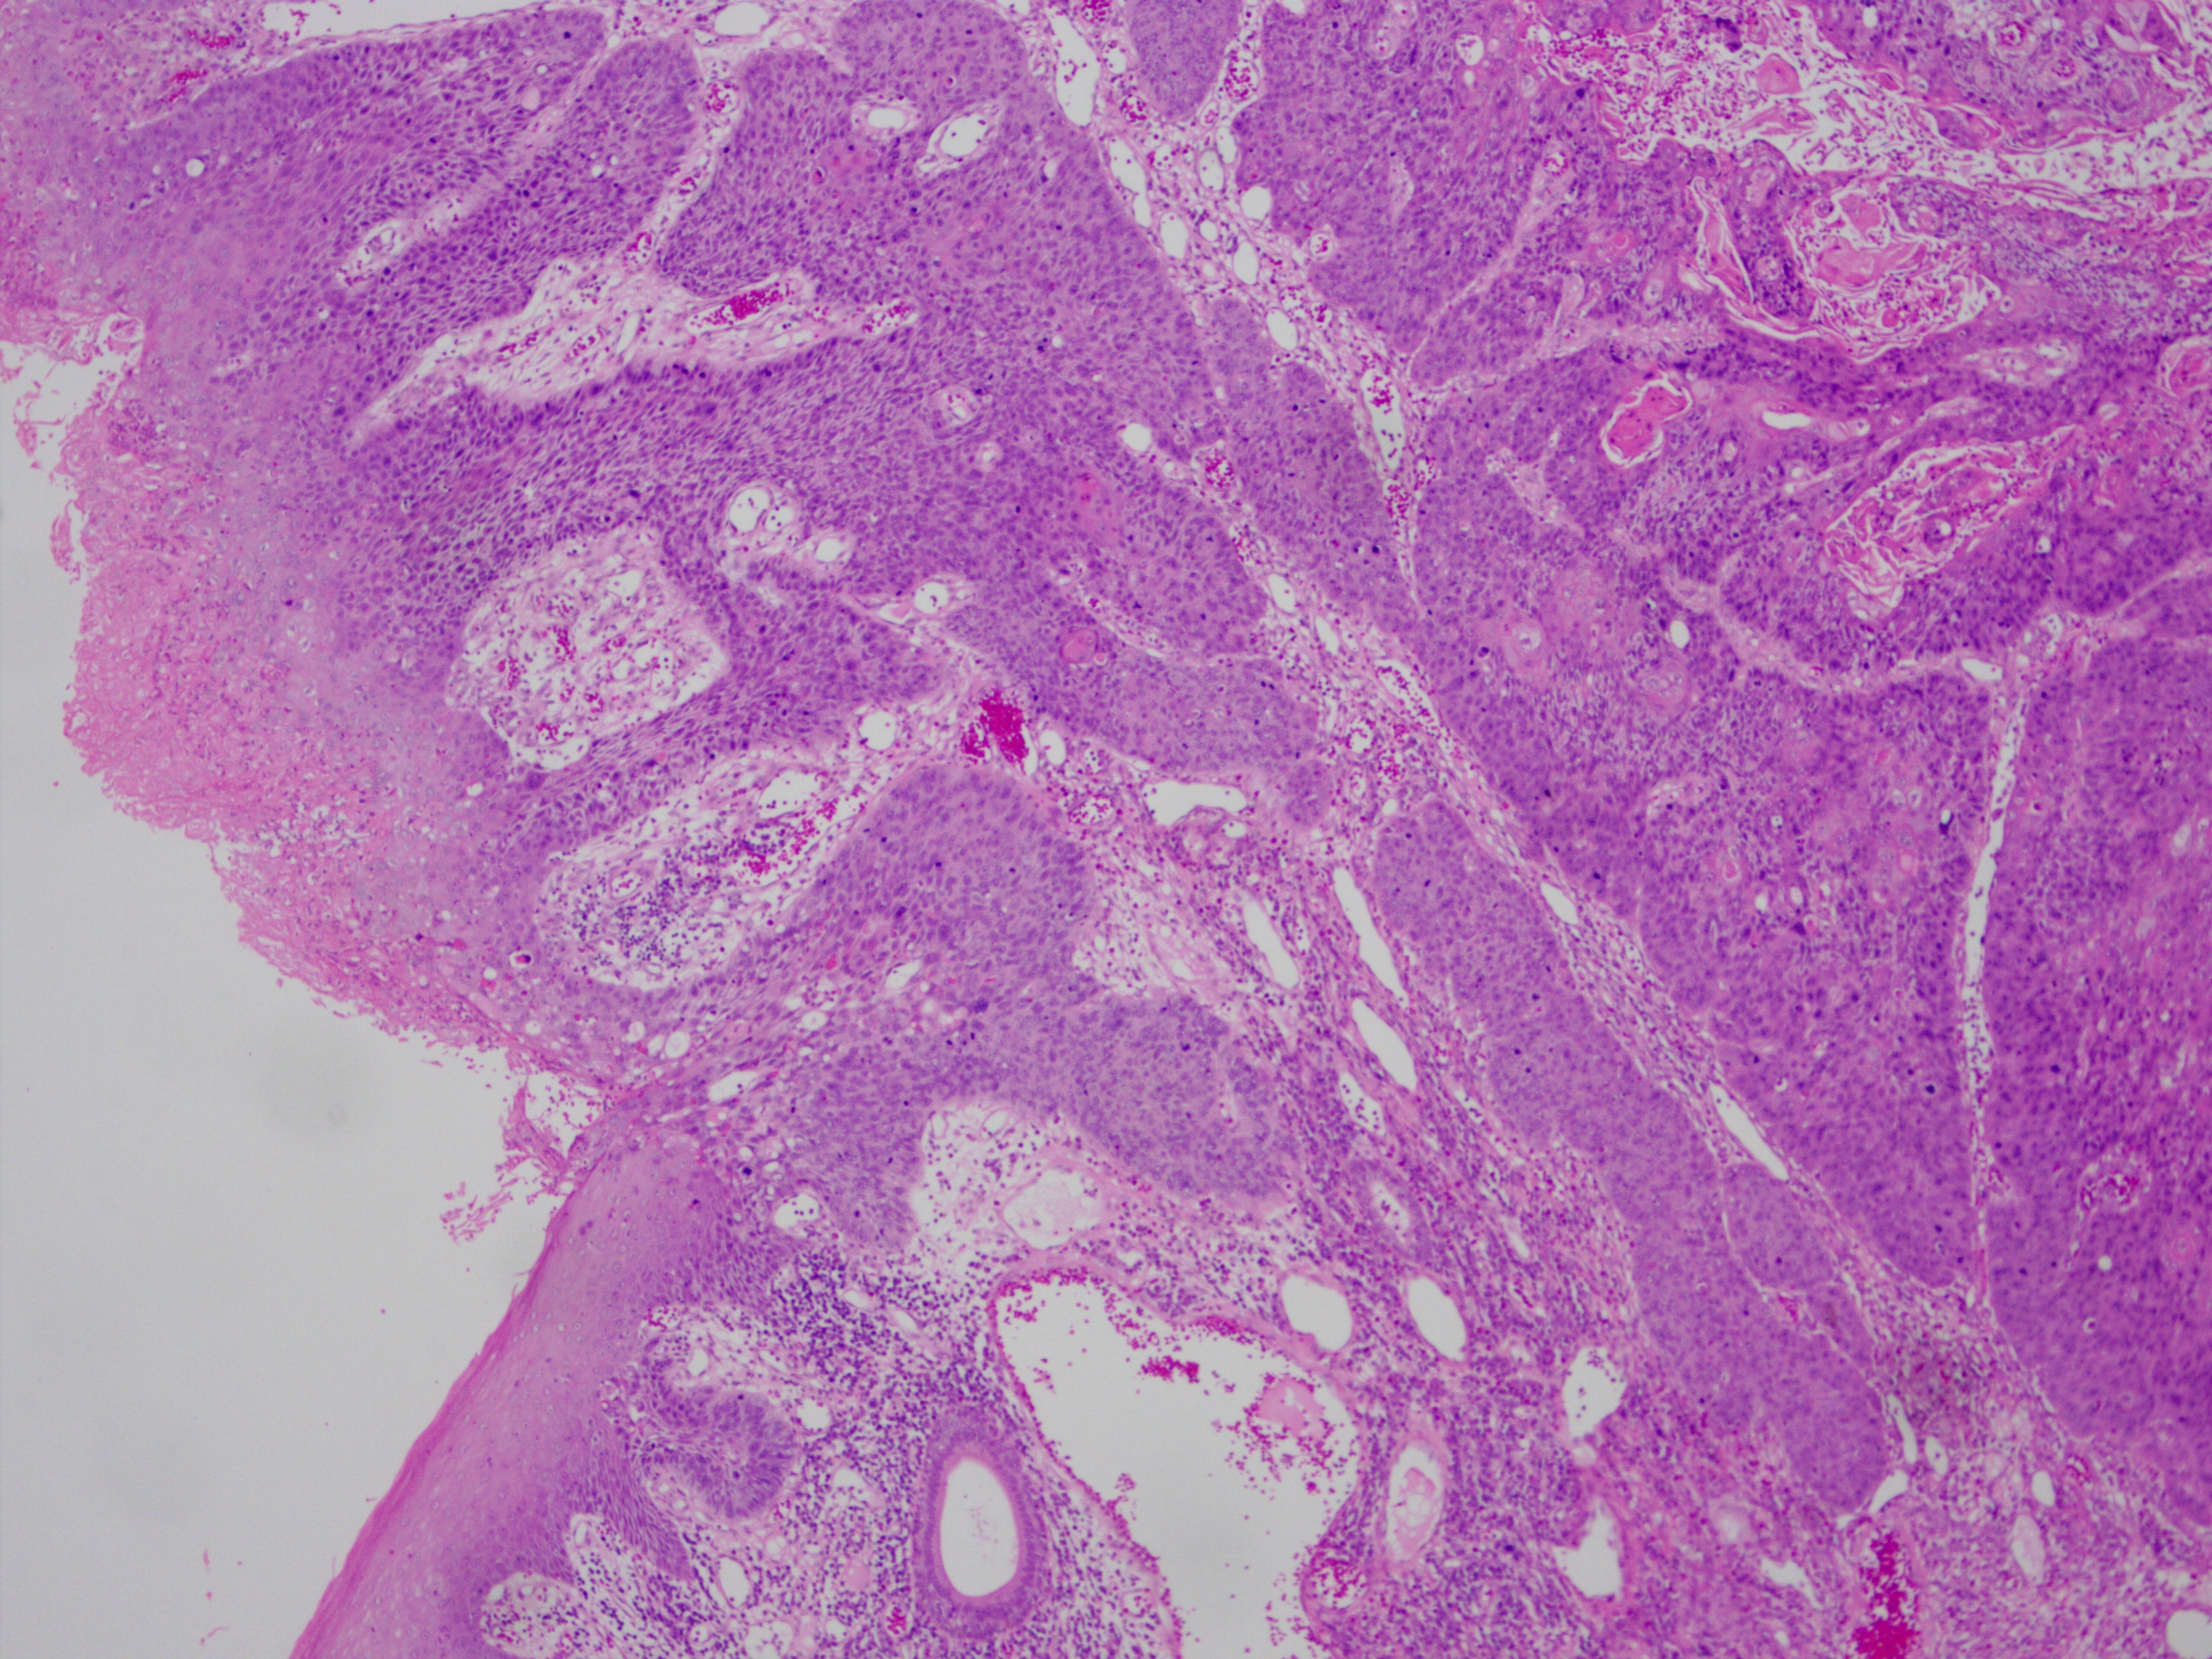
Figure 1. H&E, ×40.
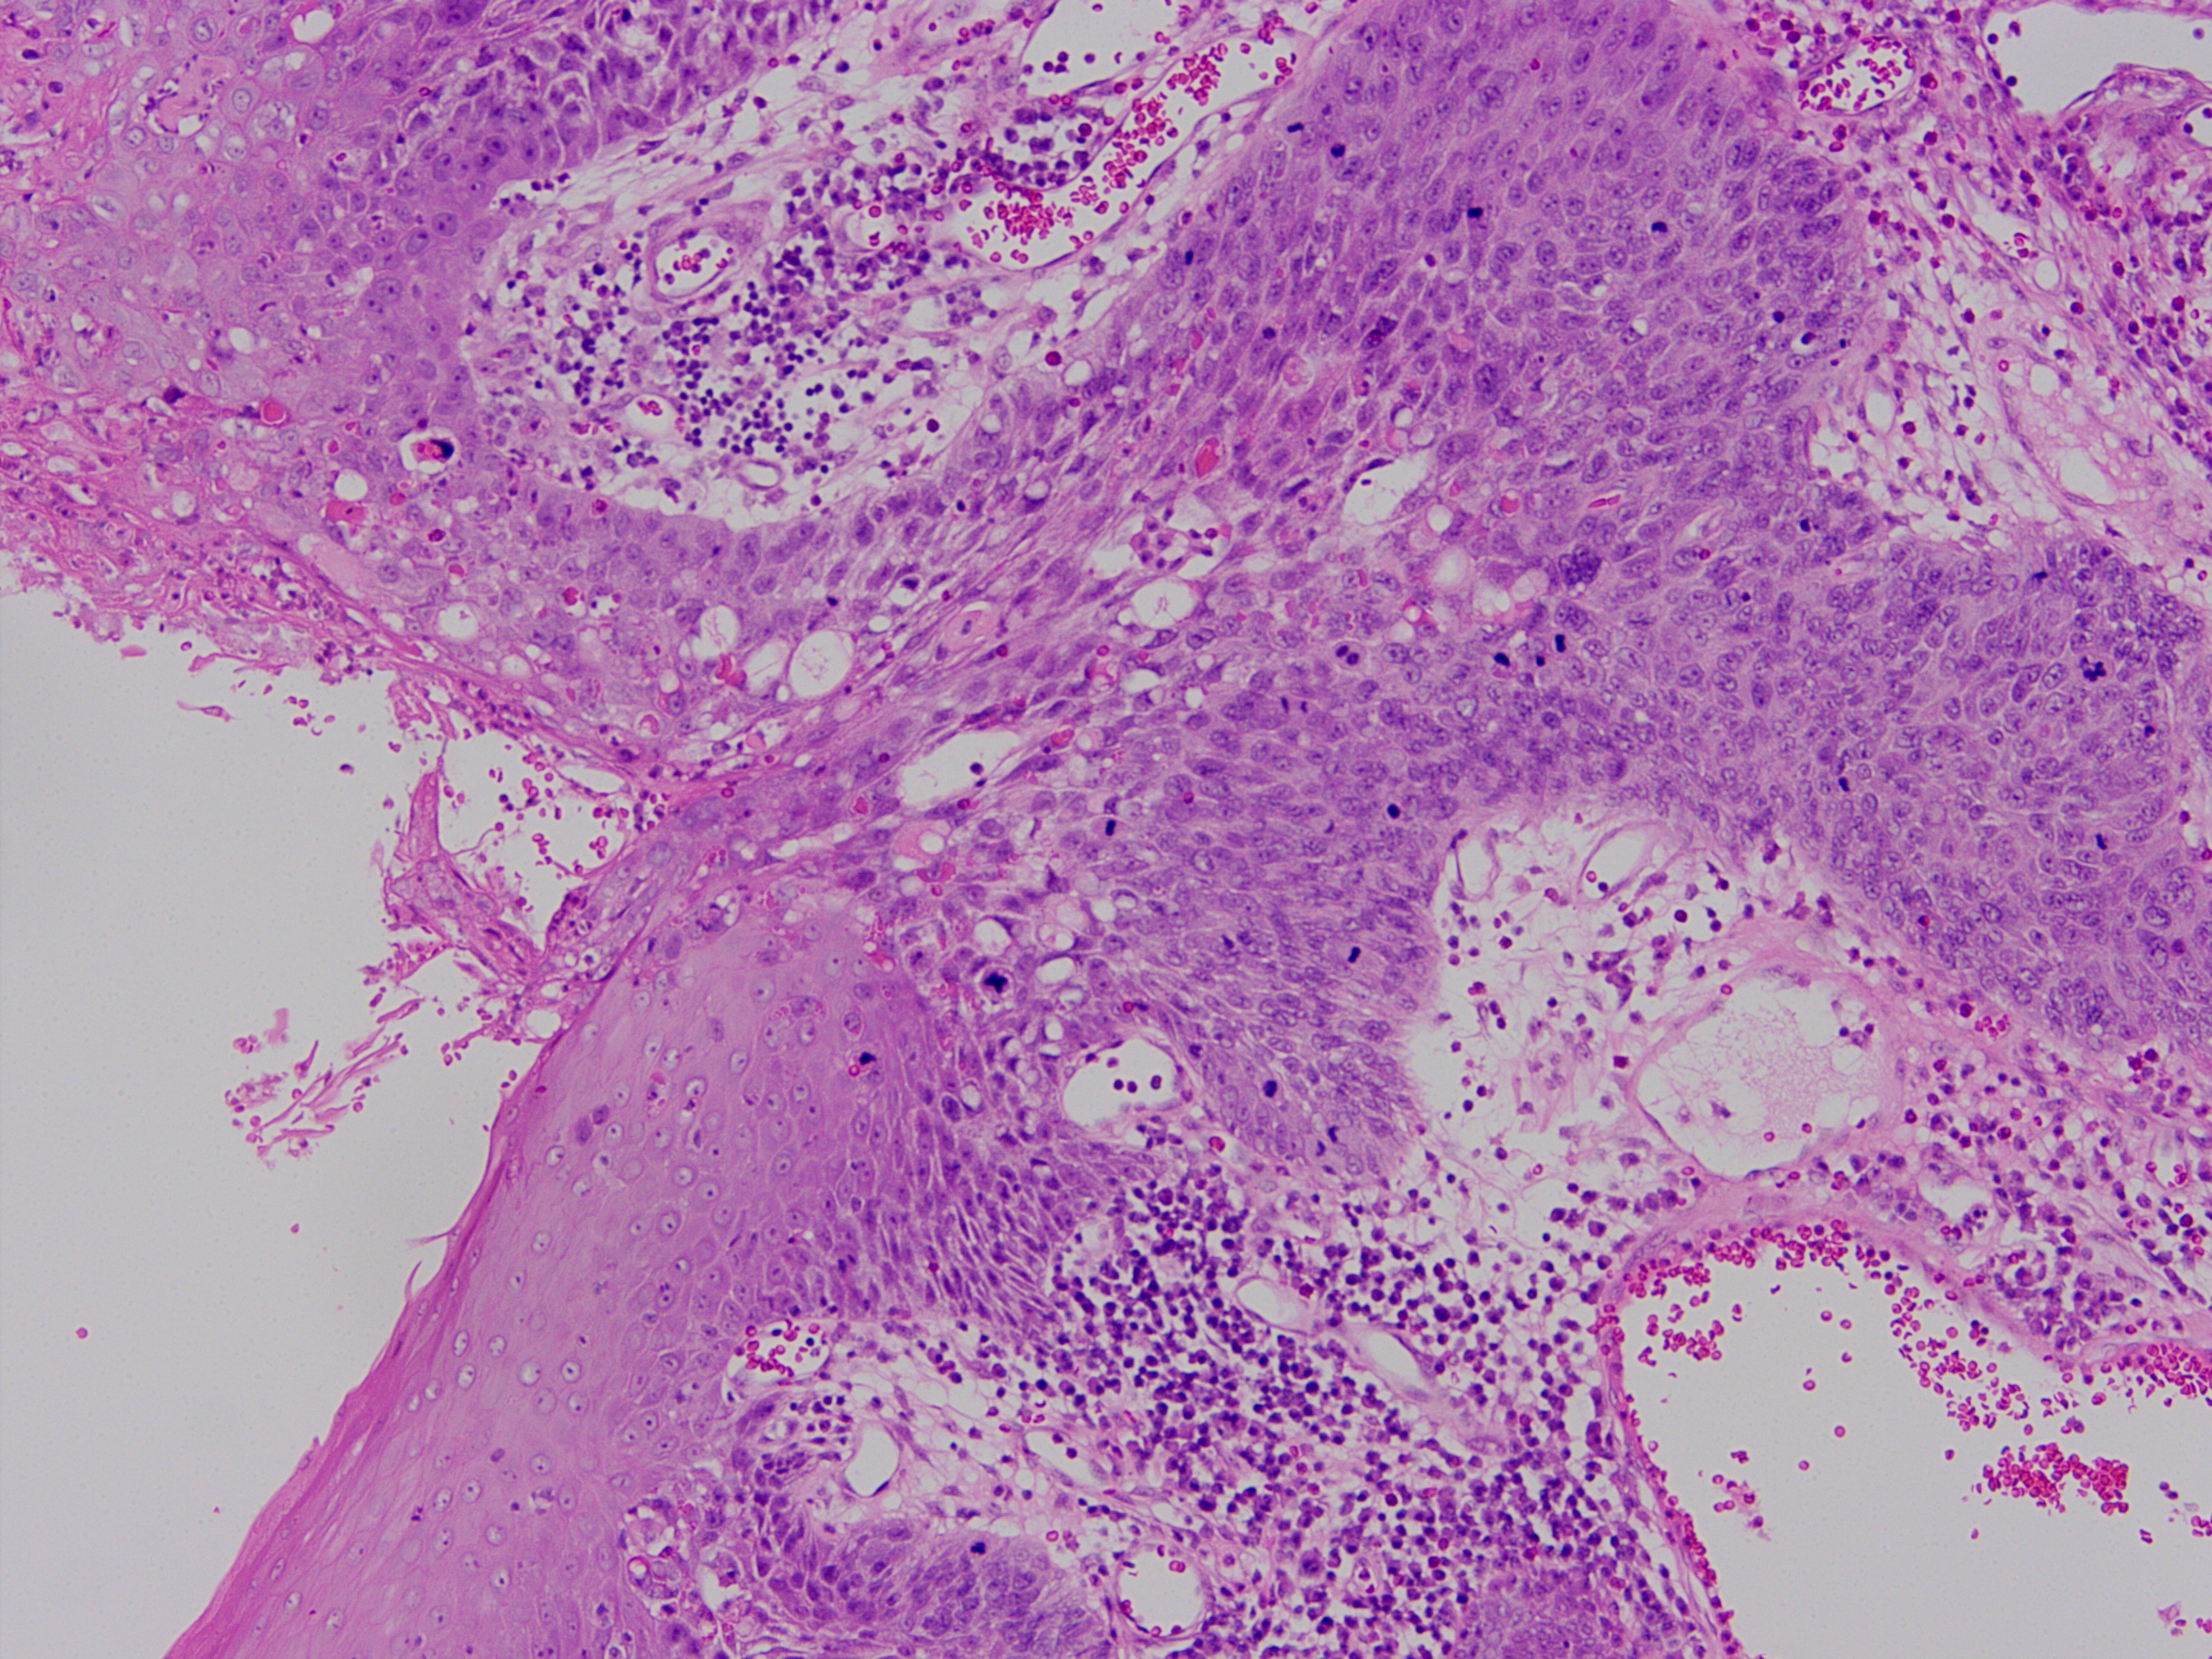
Figure 2. H&E, ×100.
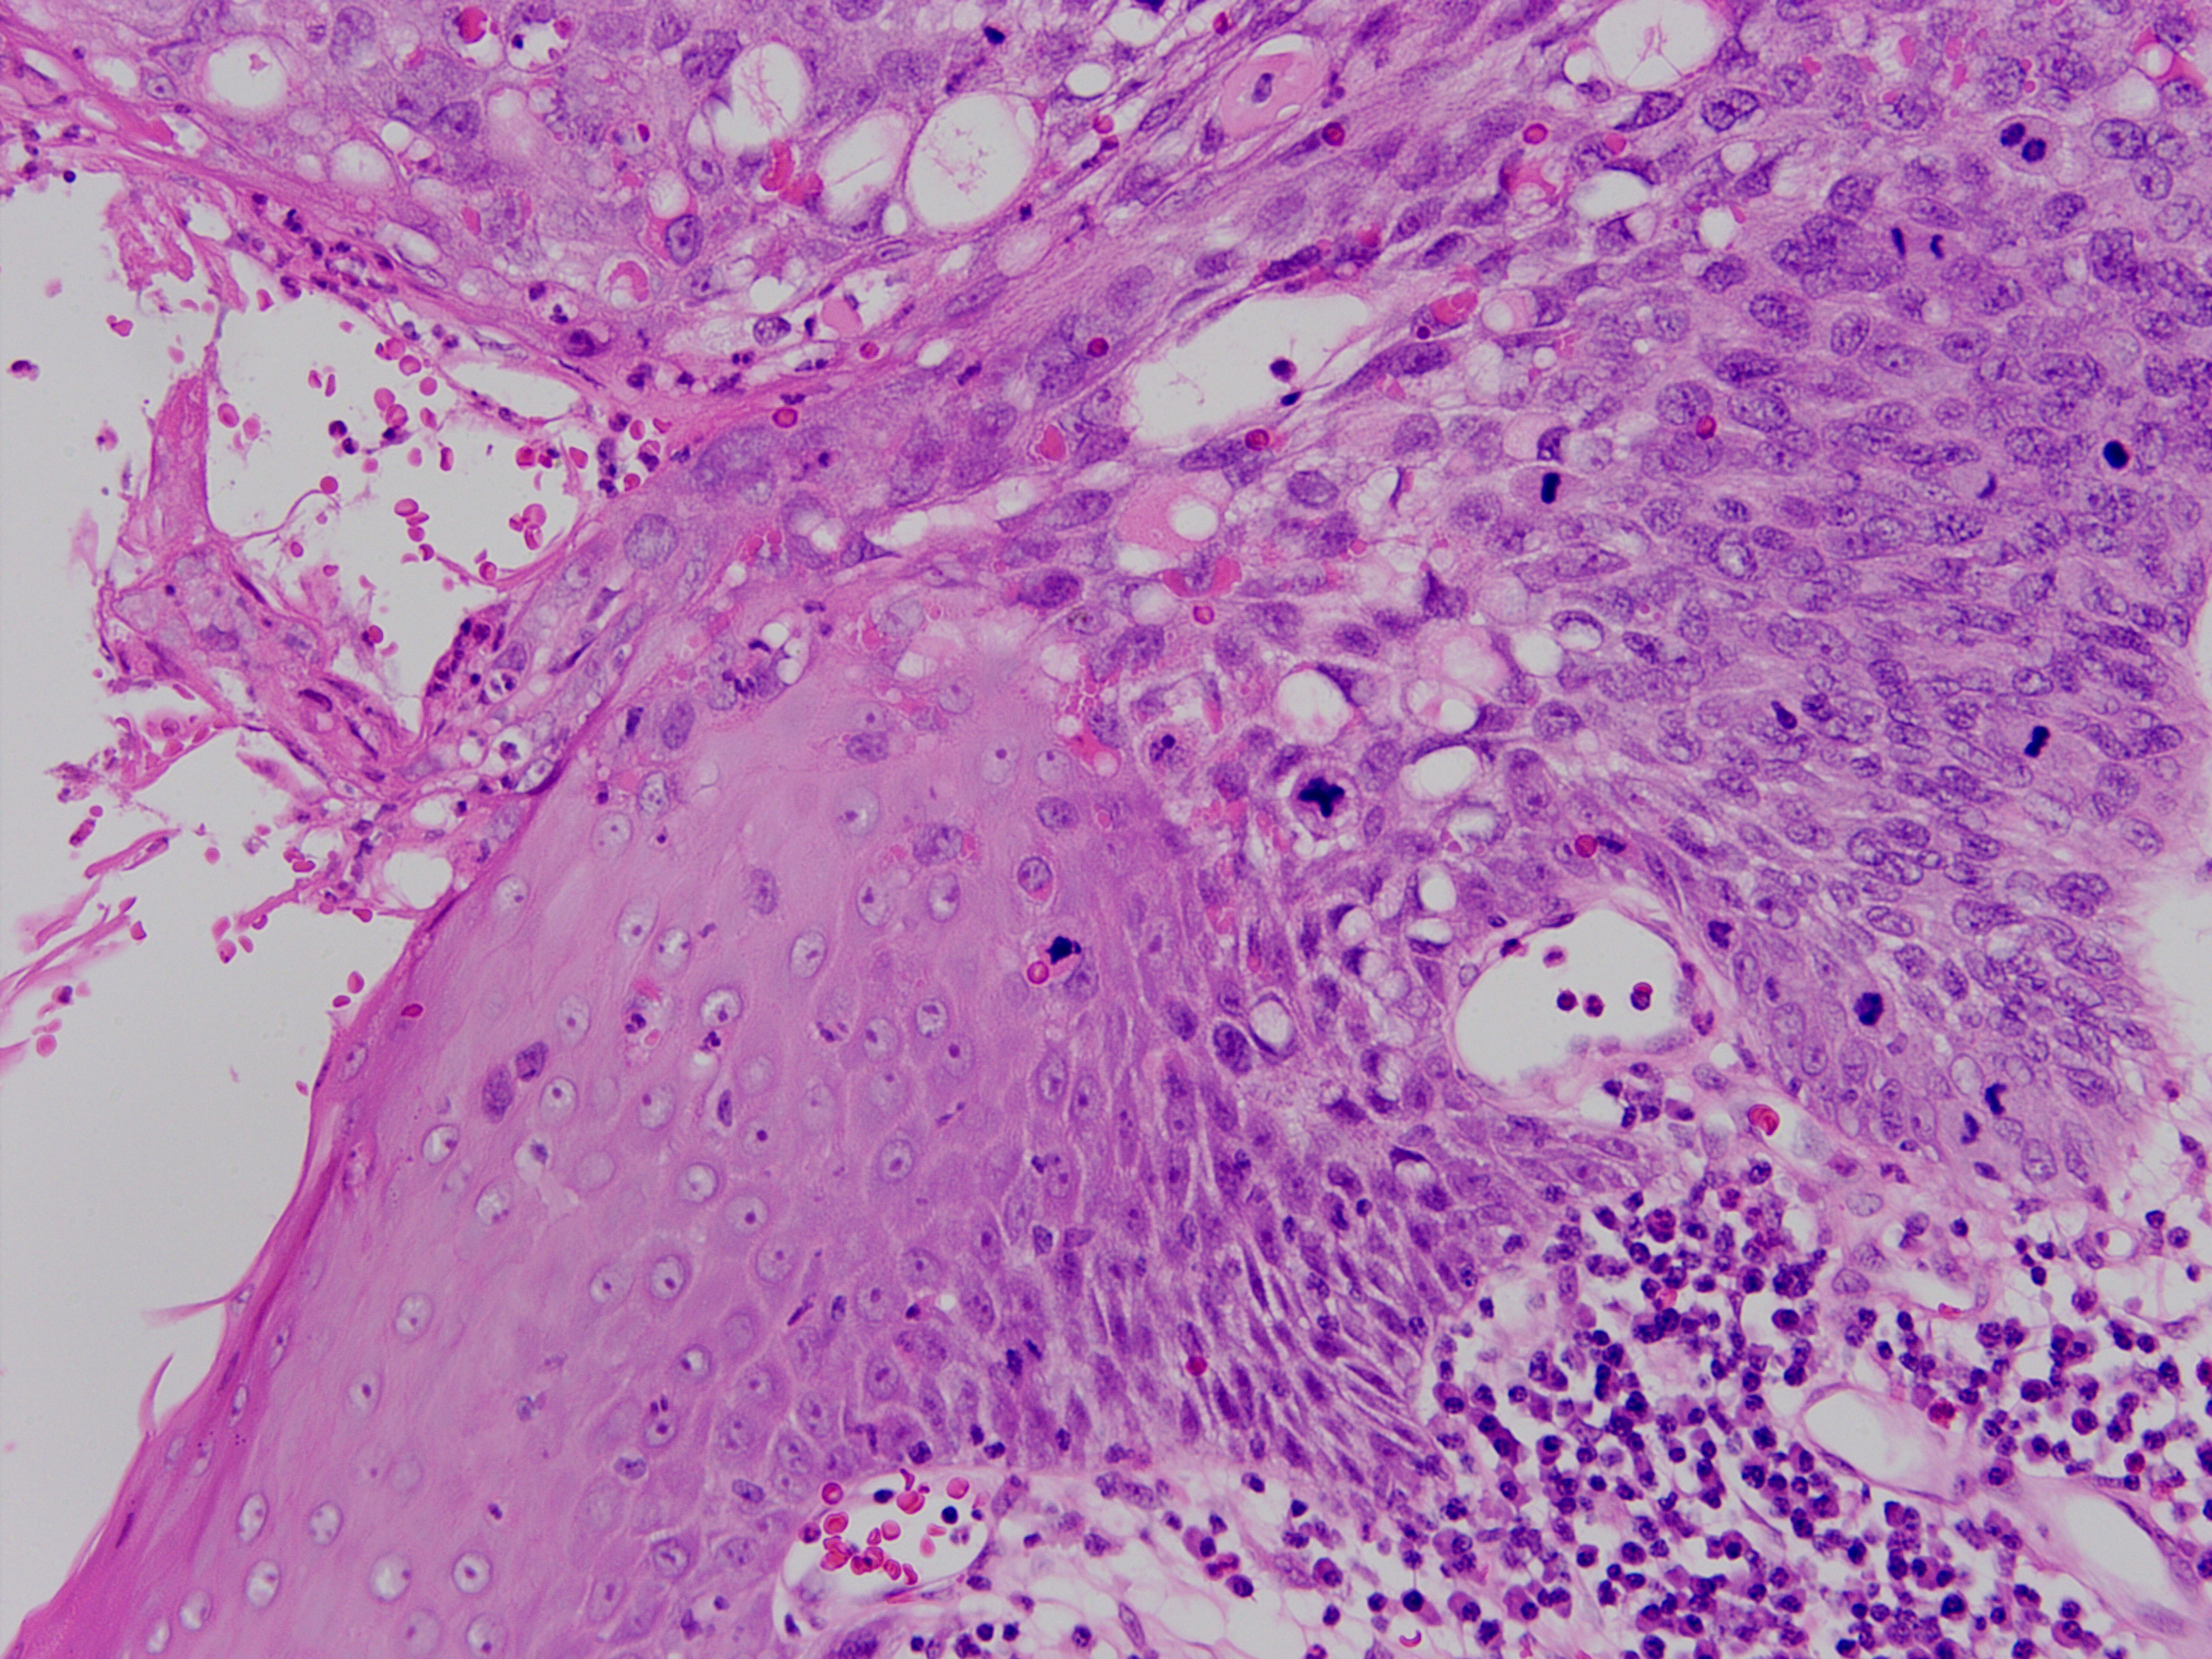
Figure 3. H&E, ×200.
H&E section from the gingiva or jaw showing the tumor.
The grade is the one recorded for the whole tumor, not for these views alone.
The patient's tumor was reported as squamous cell carcinoma, moderately differentiated.